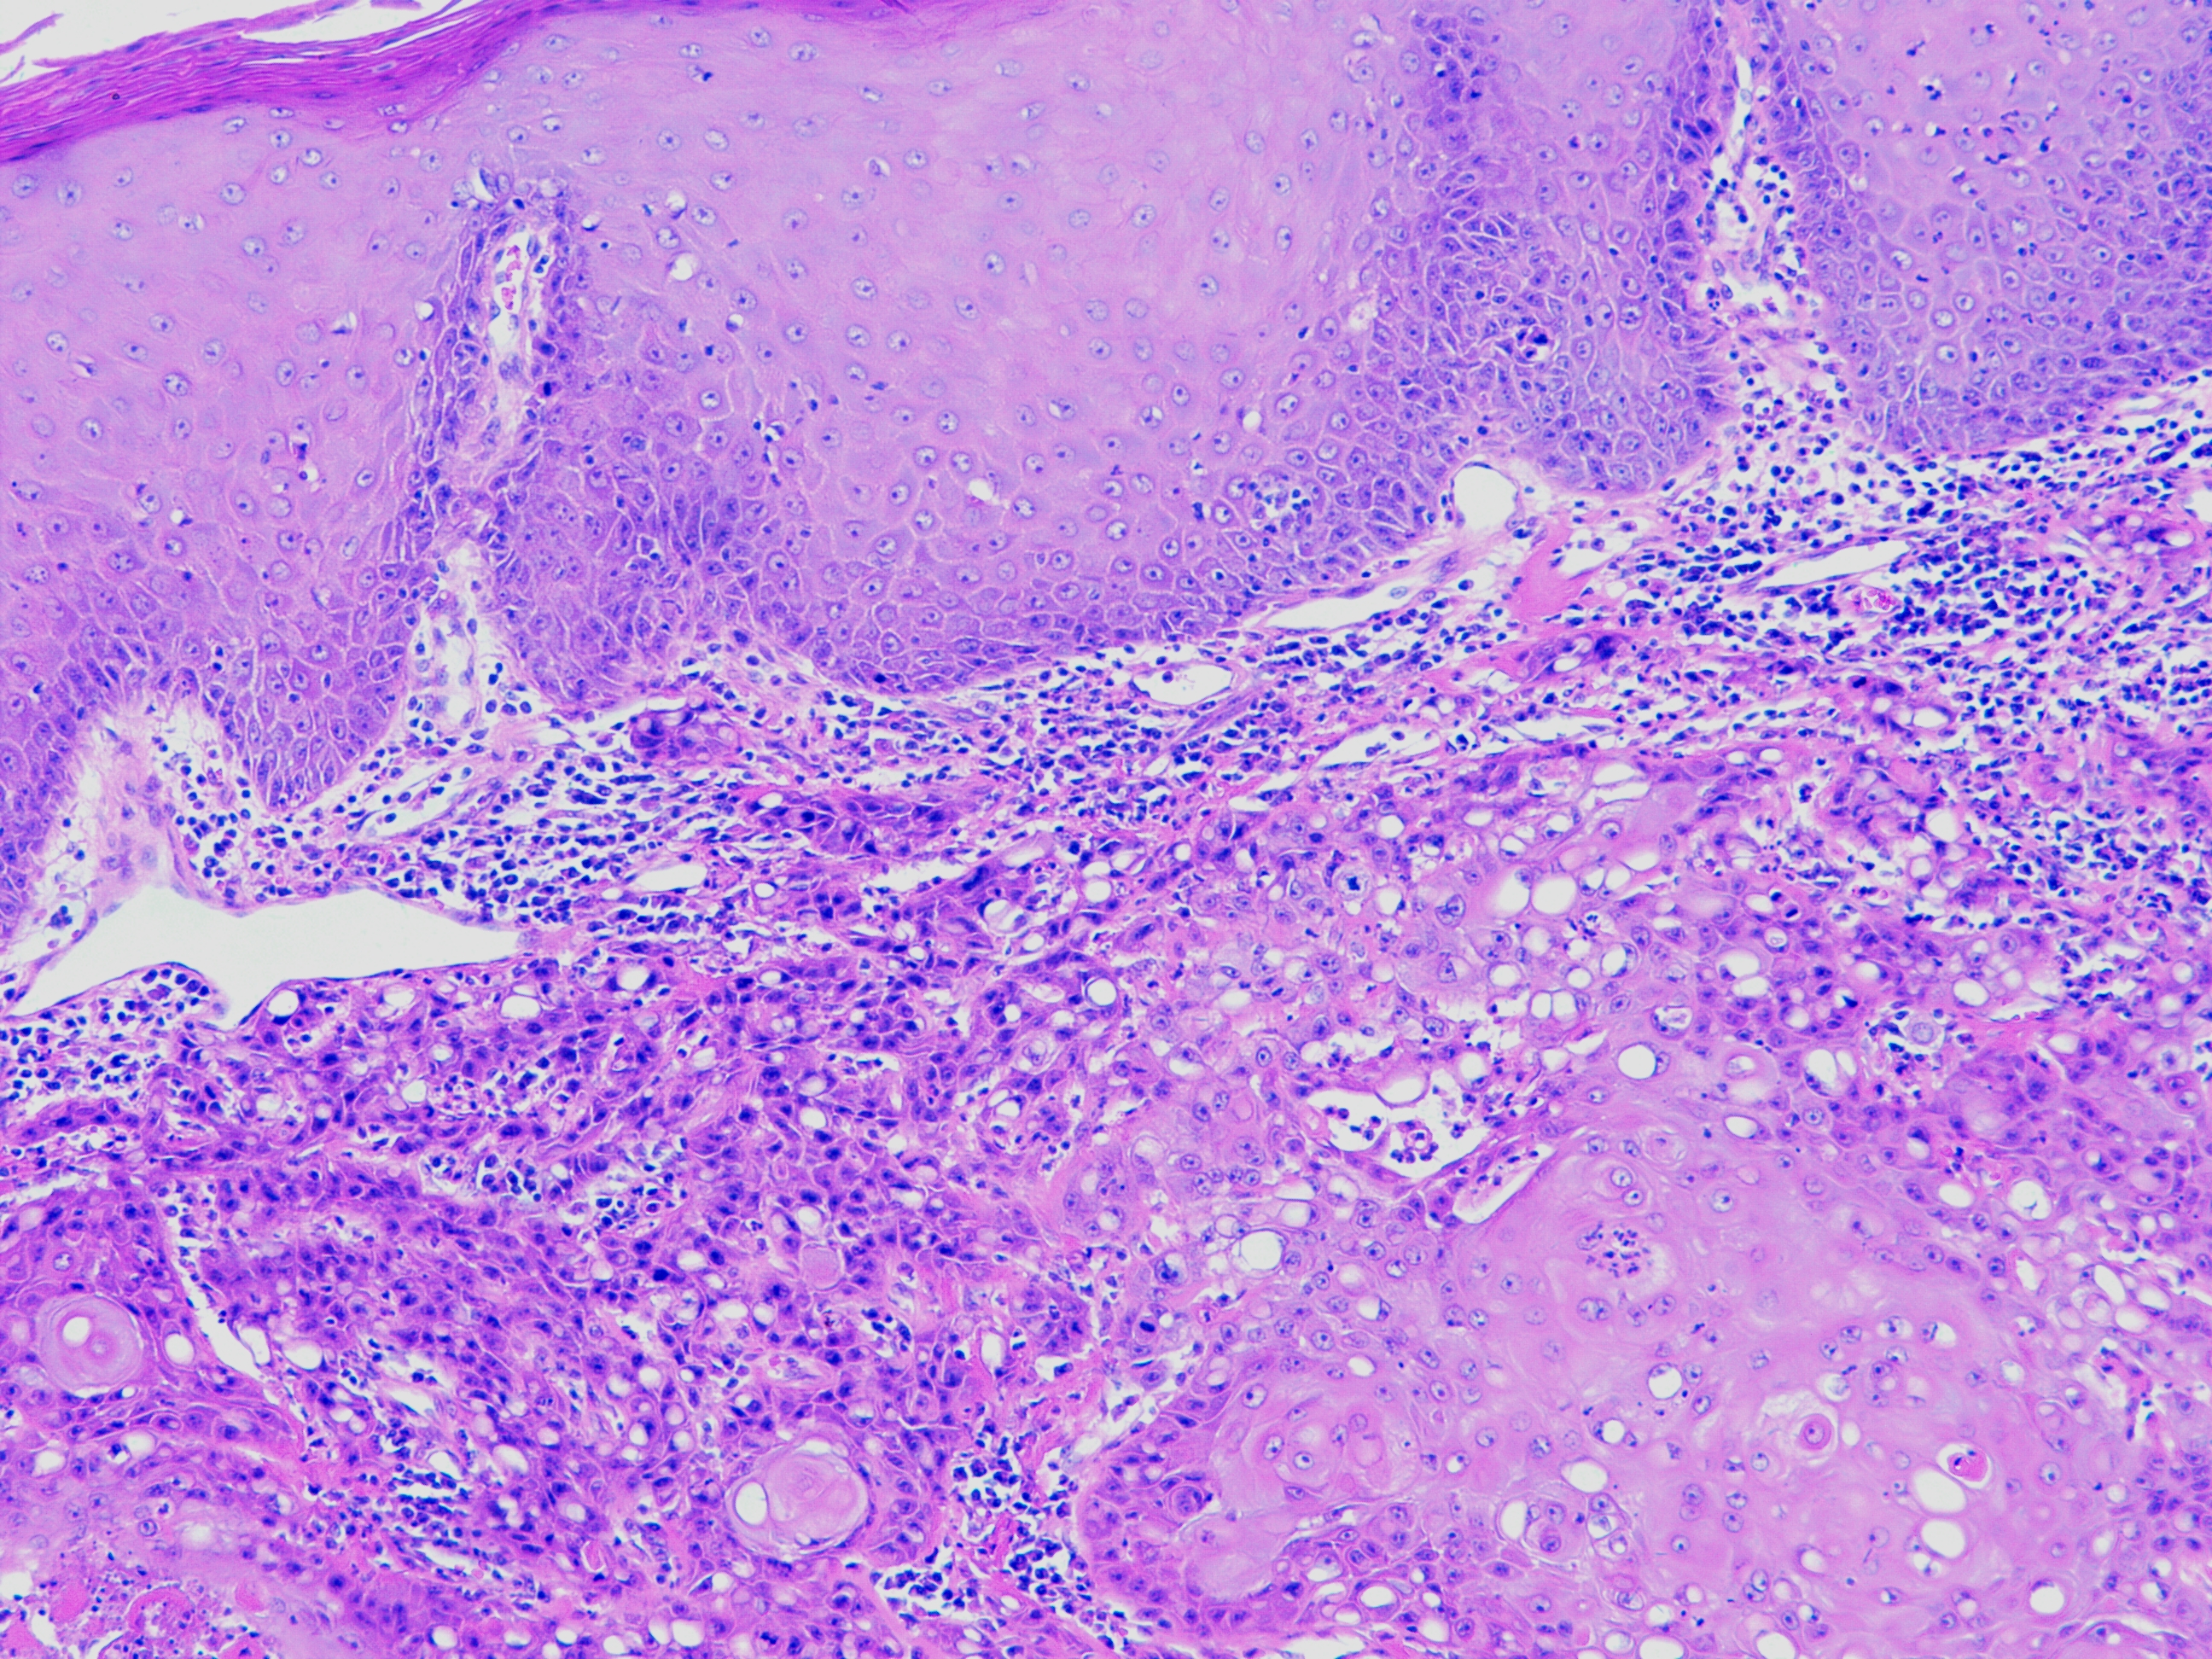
Figure 1. H&E, original magnification x100.
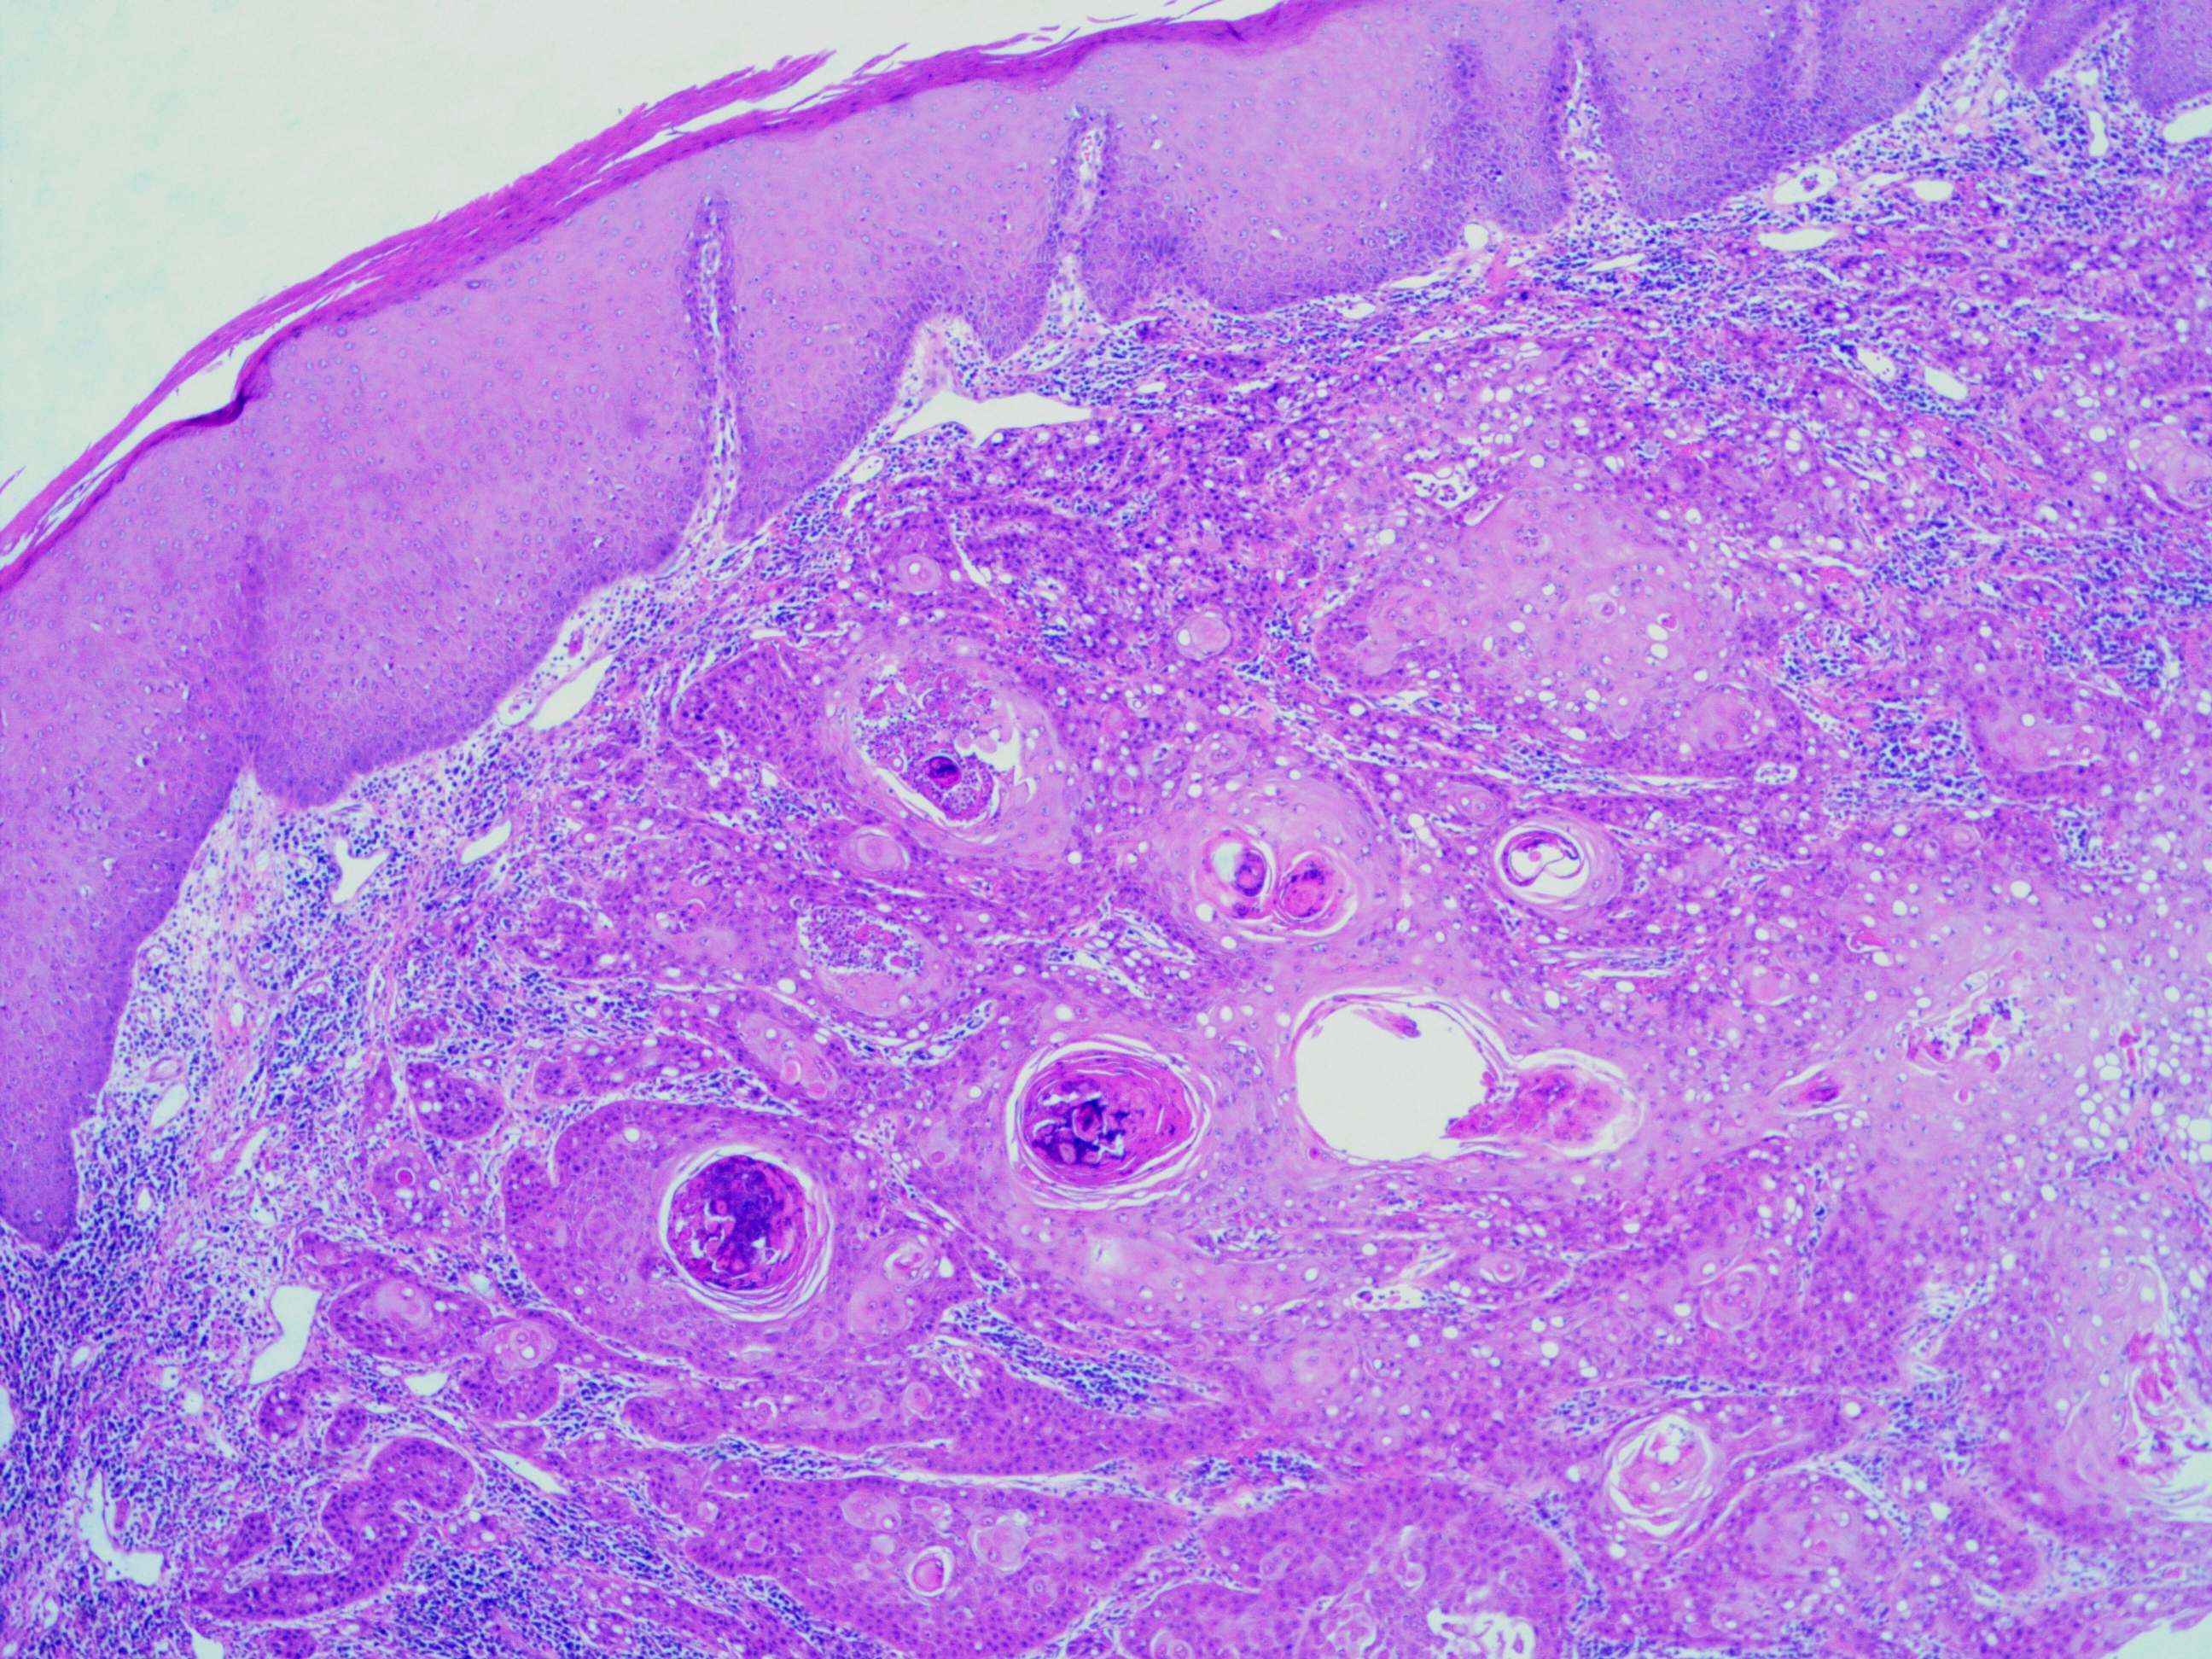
Figure 2. H&E, original magnification x40.
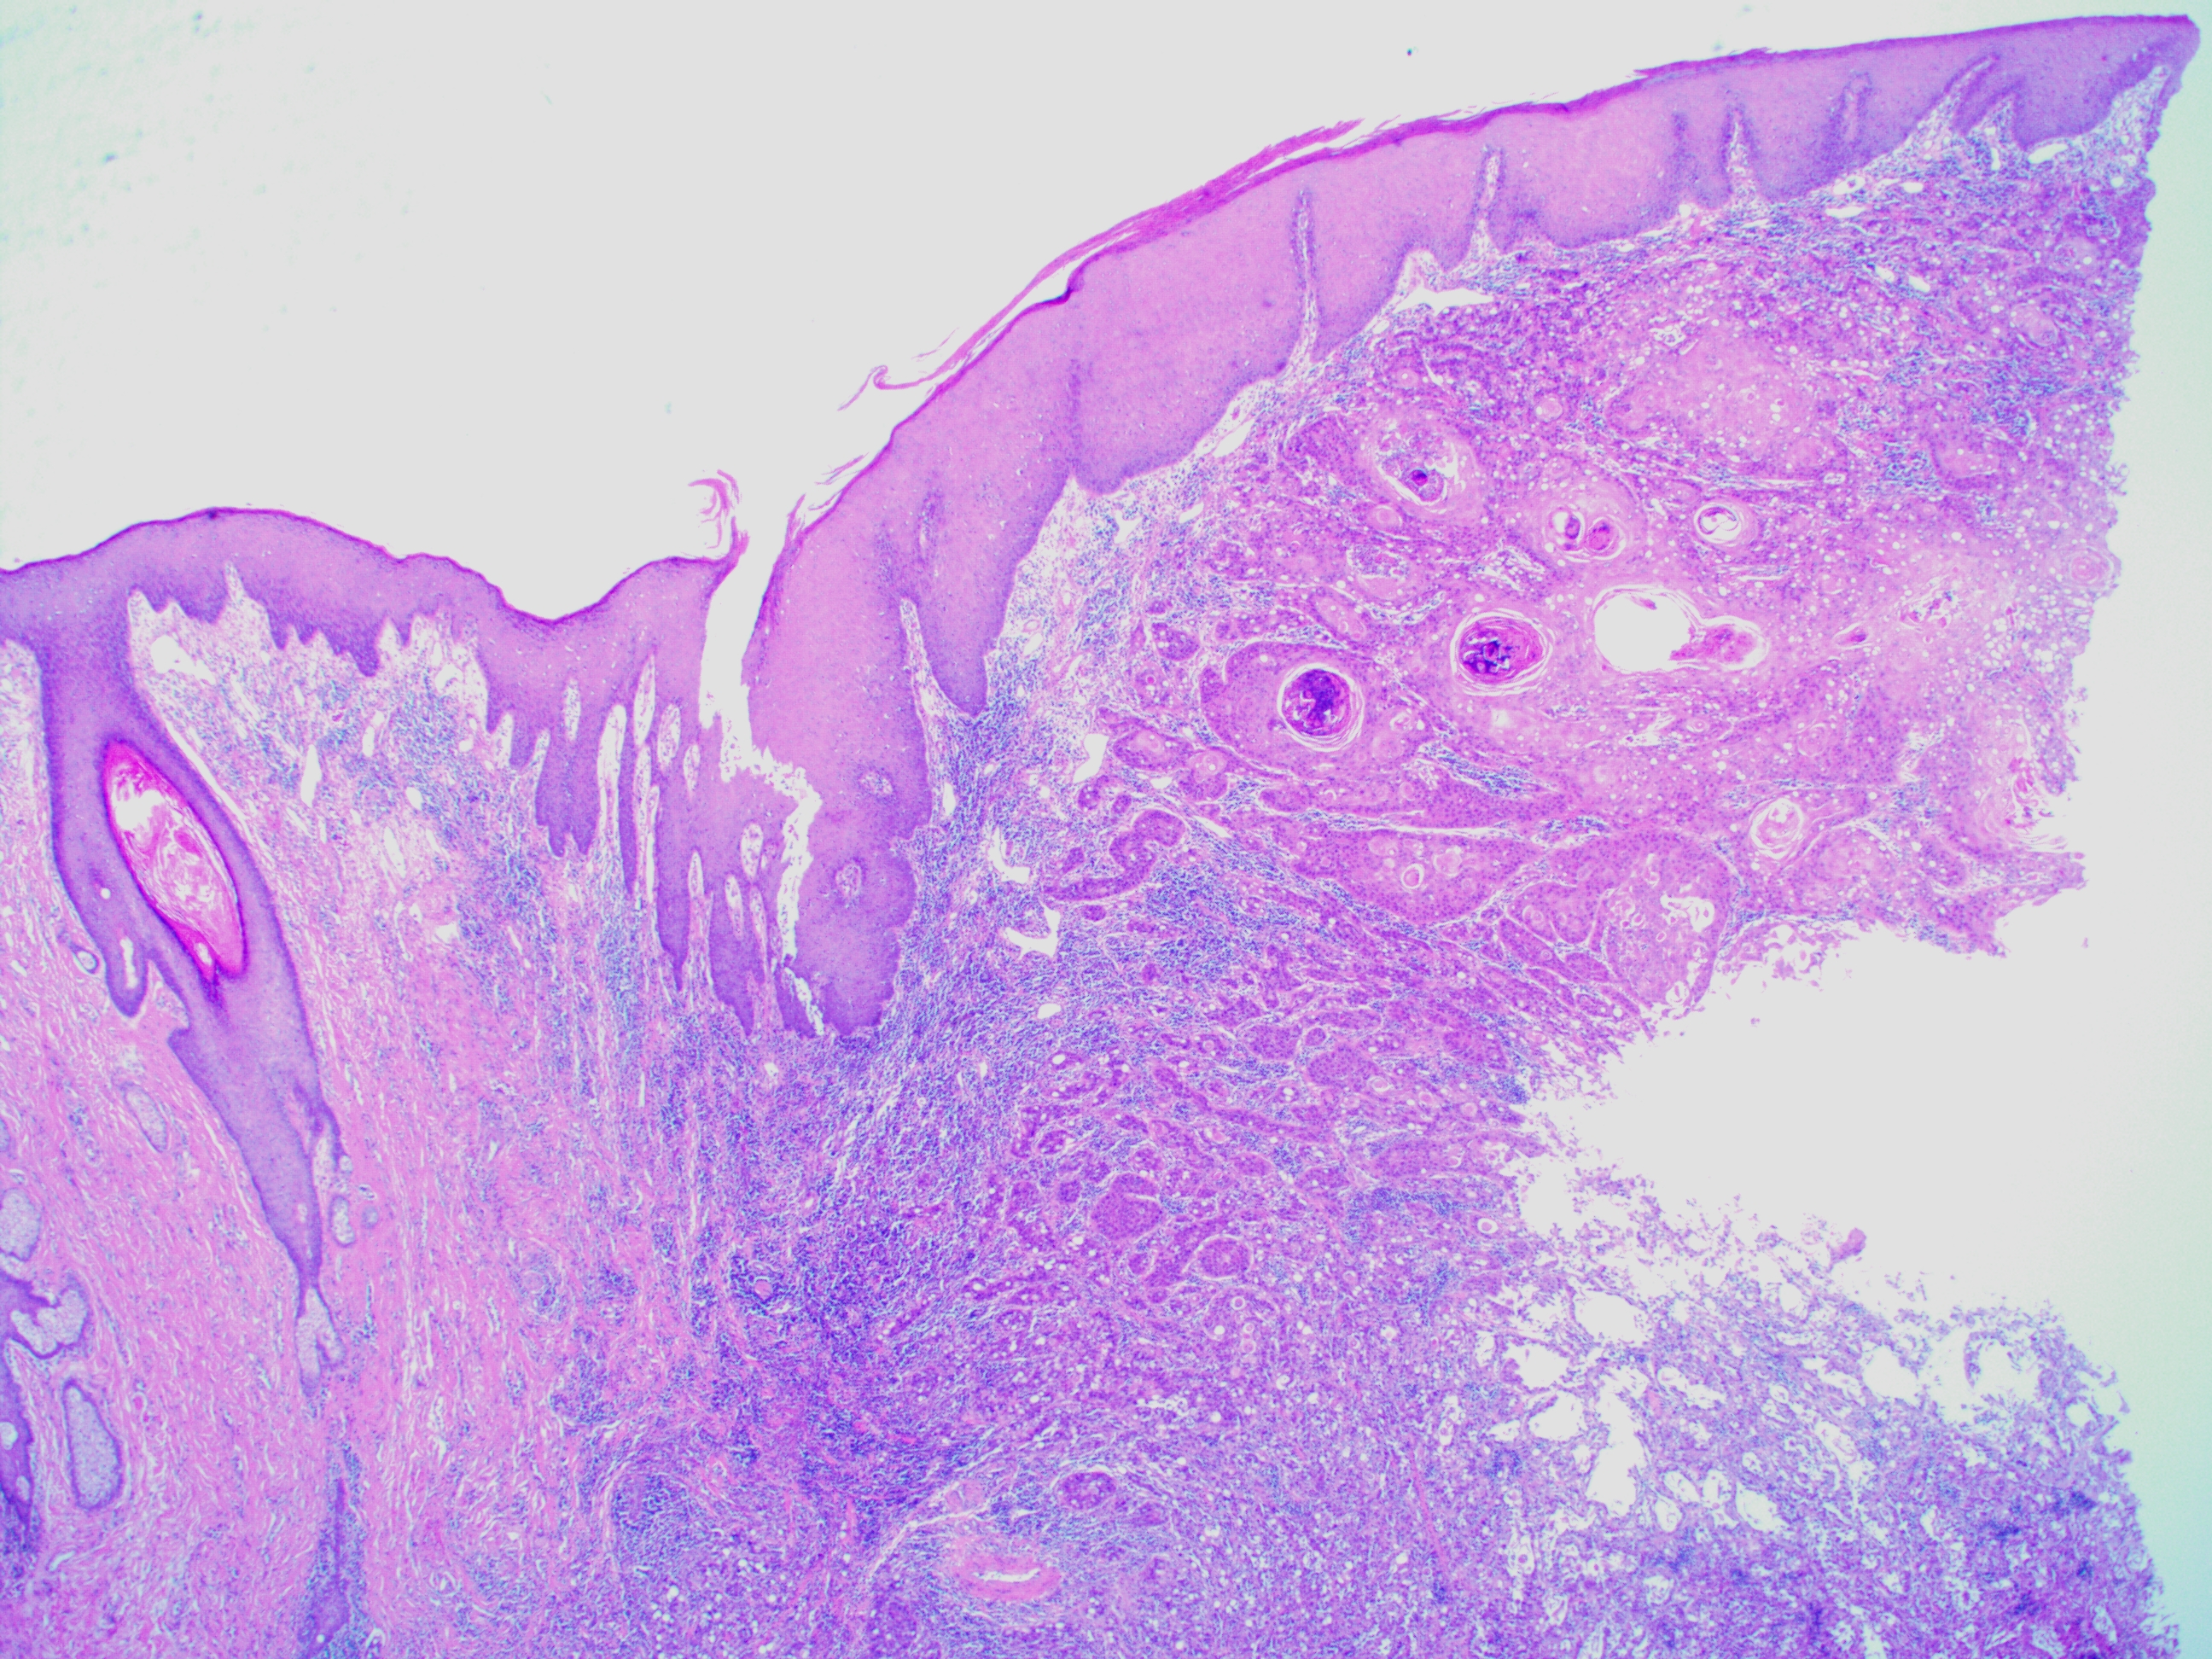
Figure 3. H&E, original magnification x20.
H&E-stained tissue from a patient who had surgery for a lesion of the oropharynx or palate. The photos show the lesion.
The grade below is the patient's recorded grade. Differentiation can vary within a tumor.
Pathology gave a diagnosis of moderately differentiated squamous cell carcinoma of the oropharynx or palate.